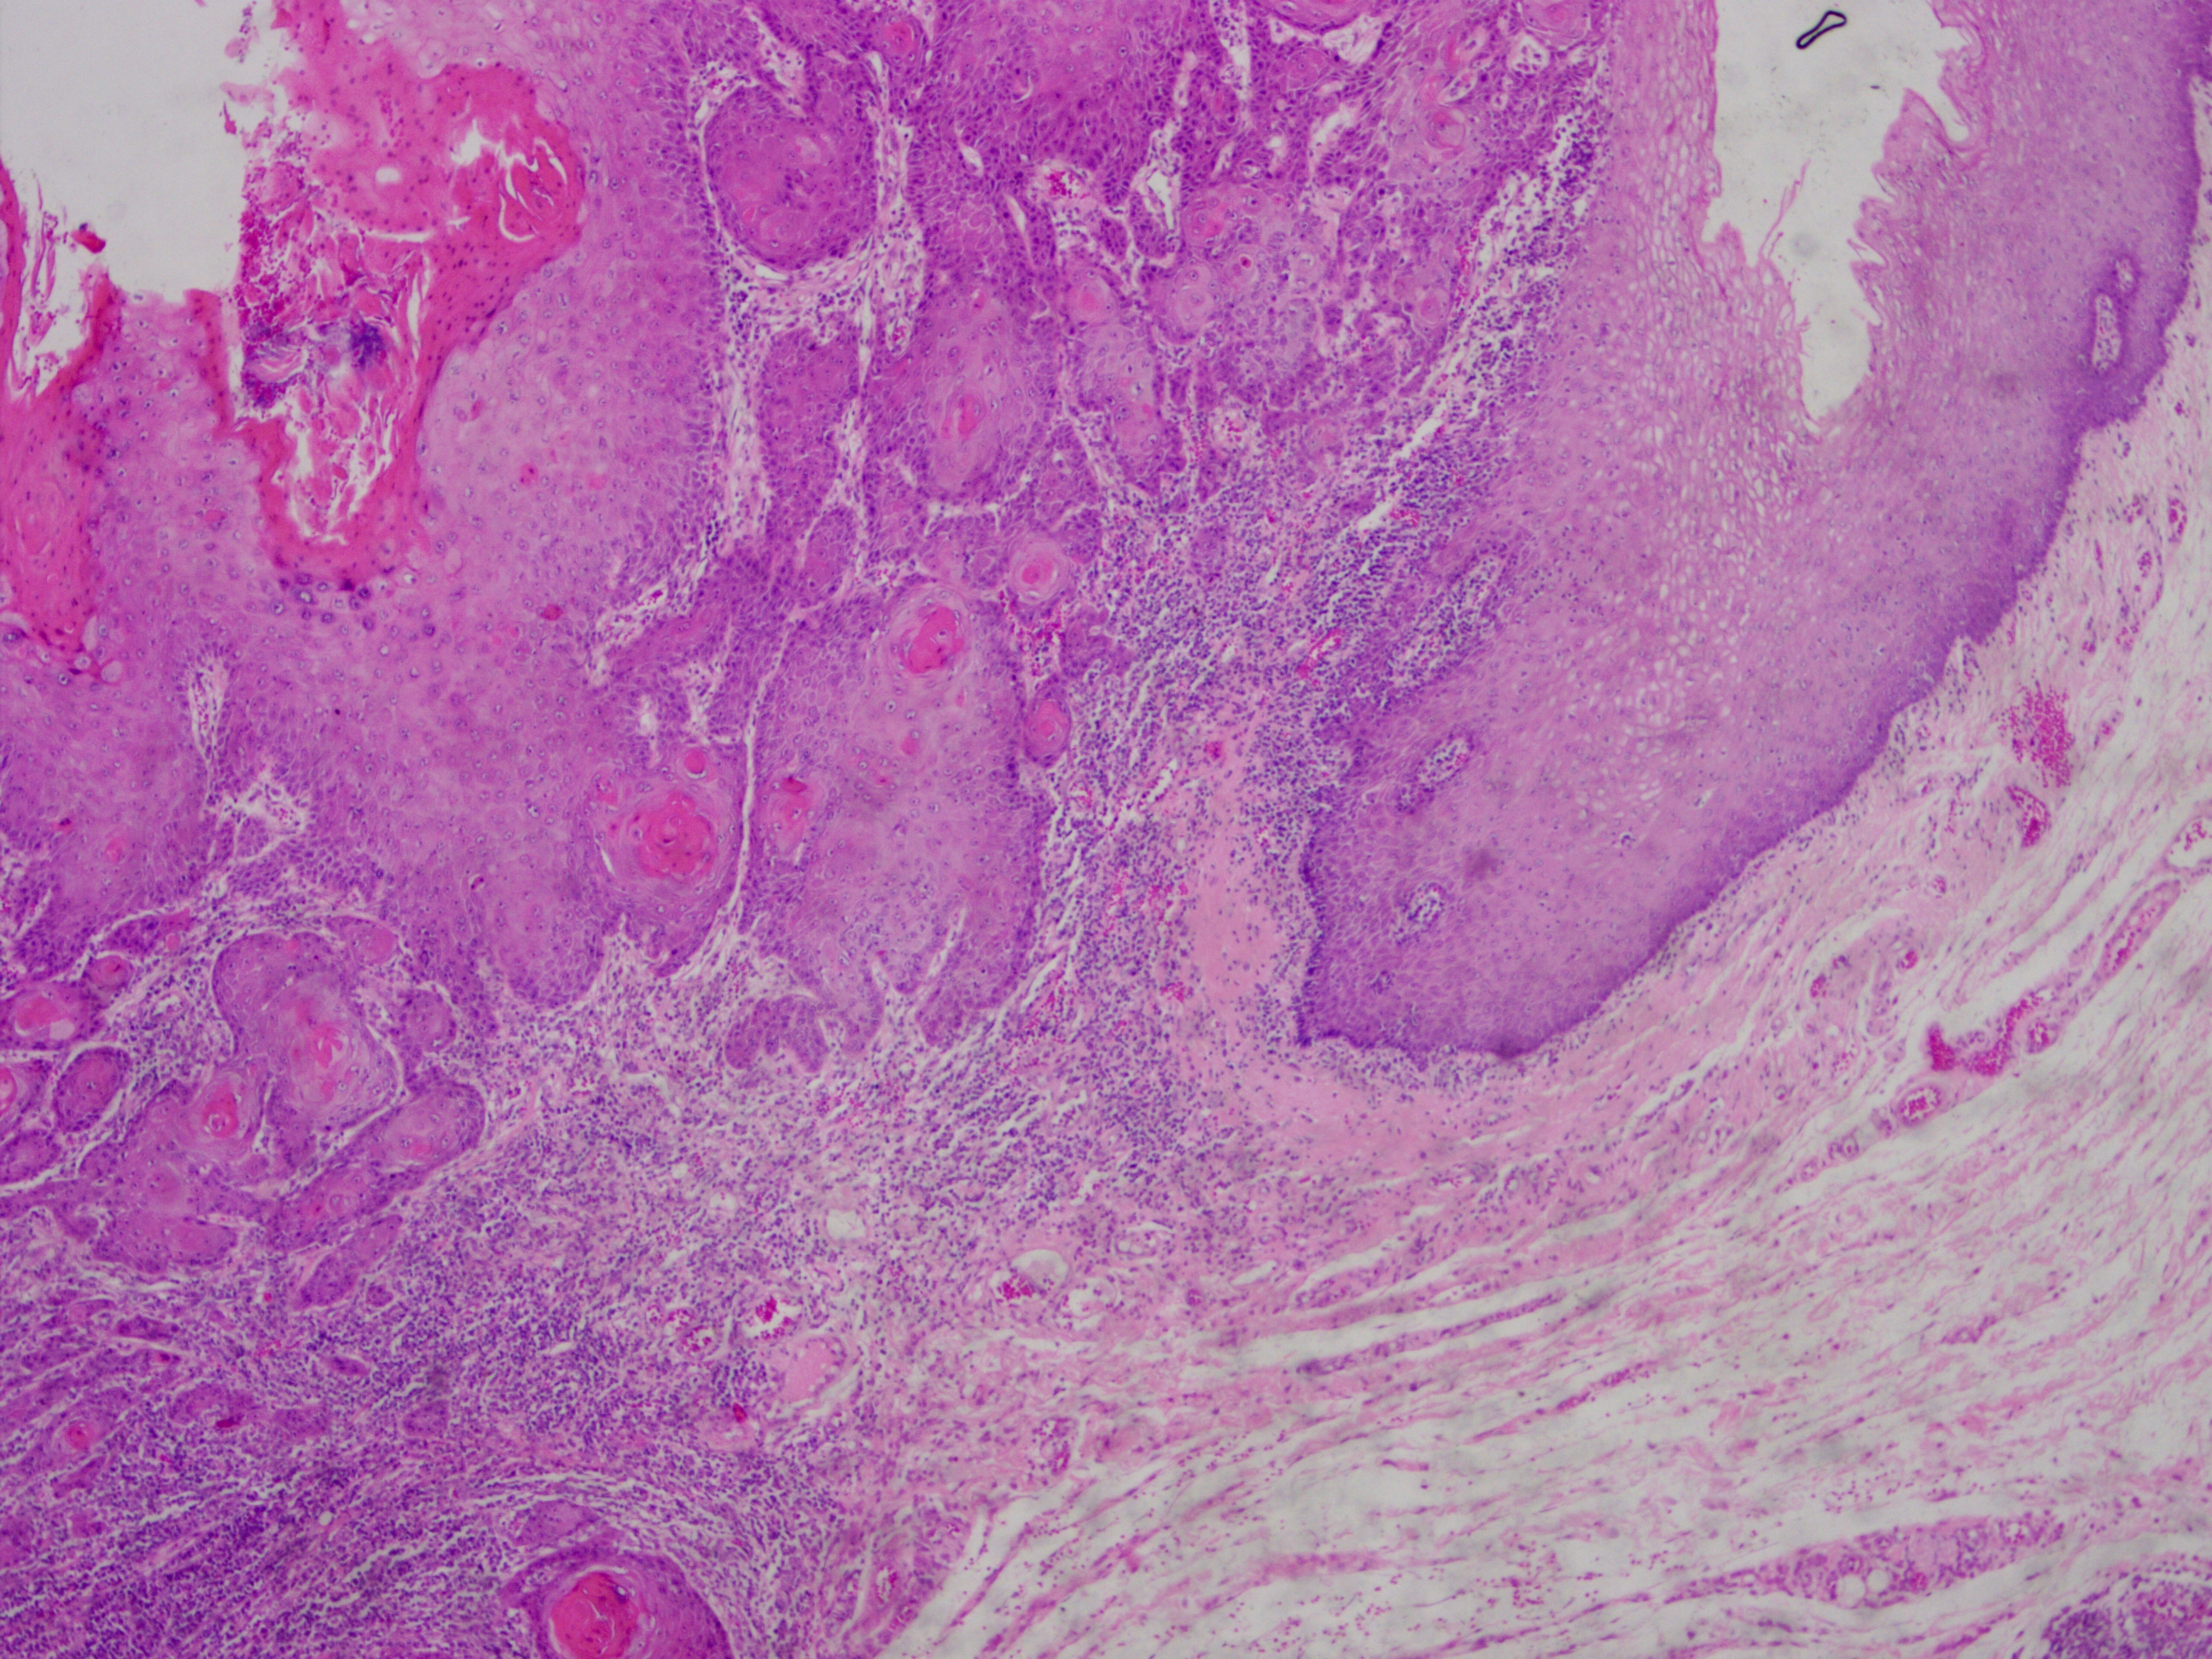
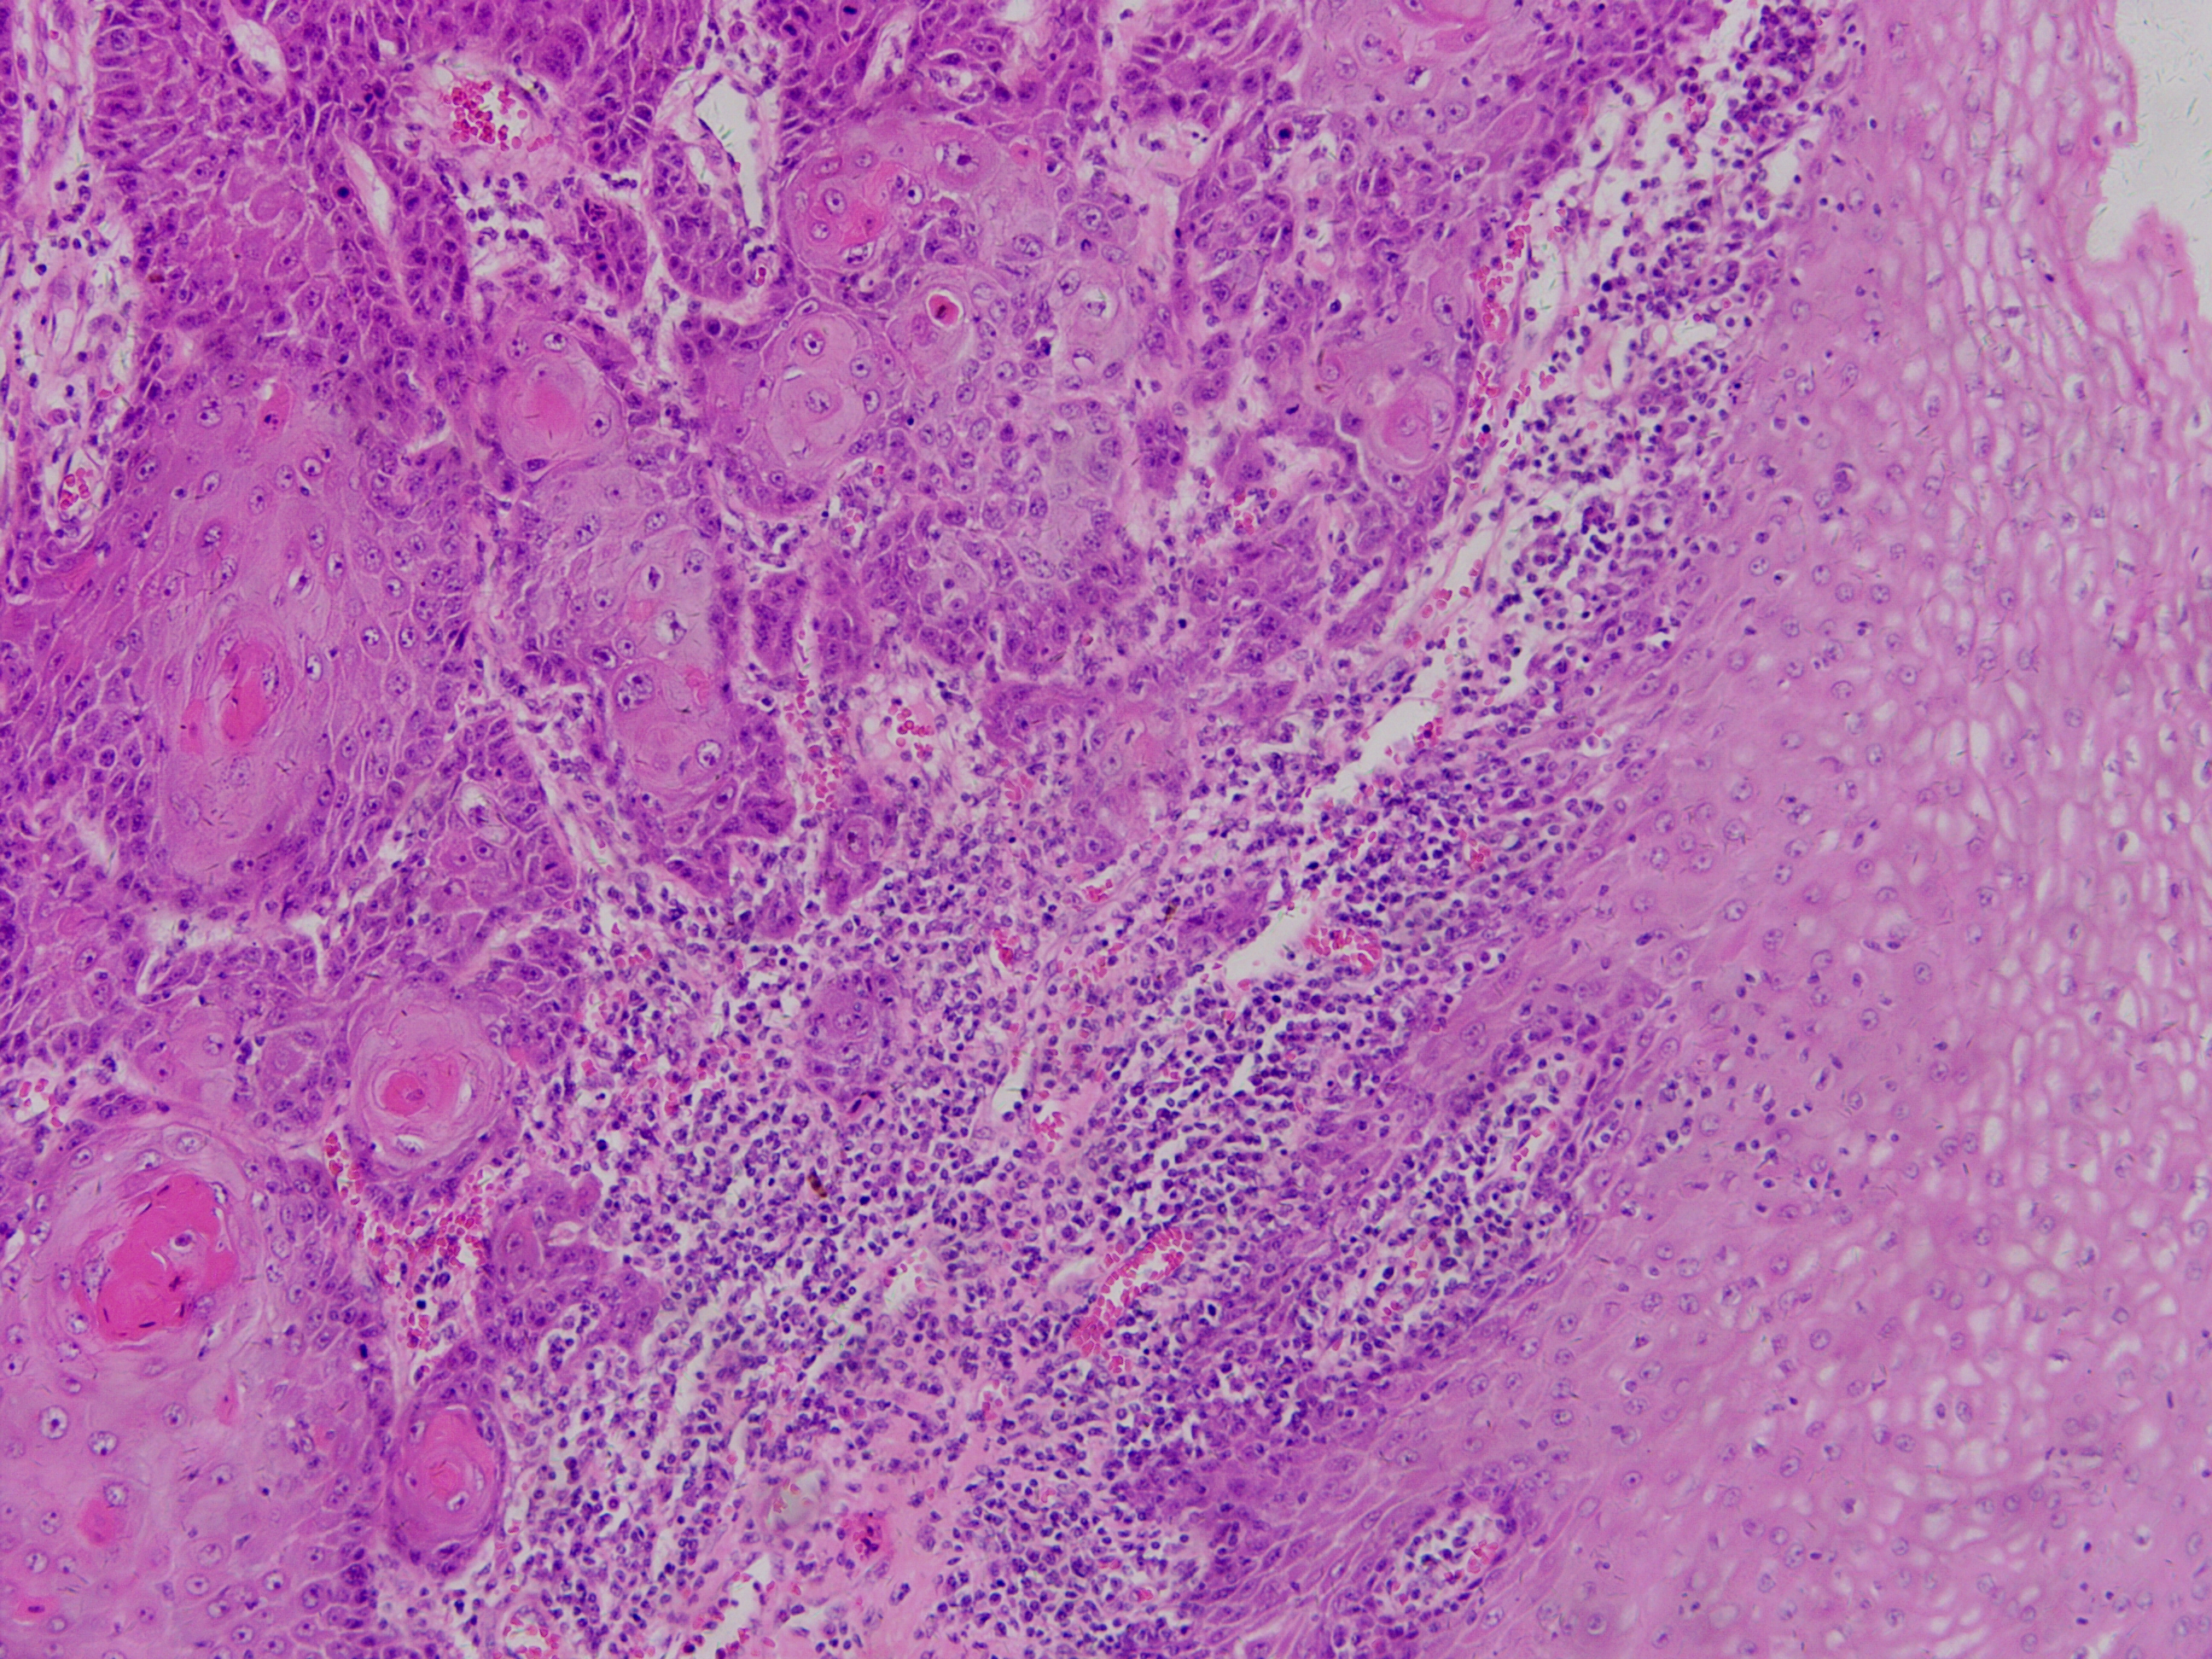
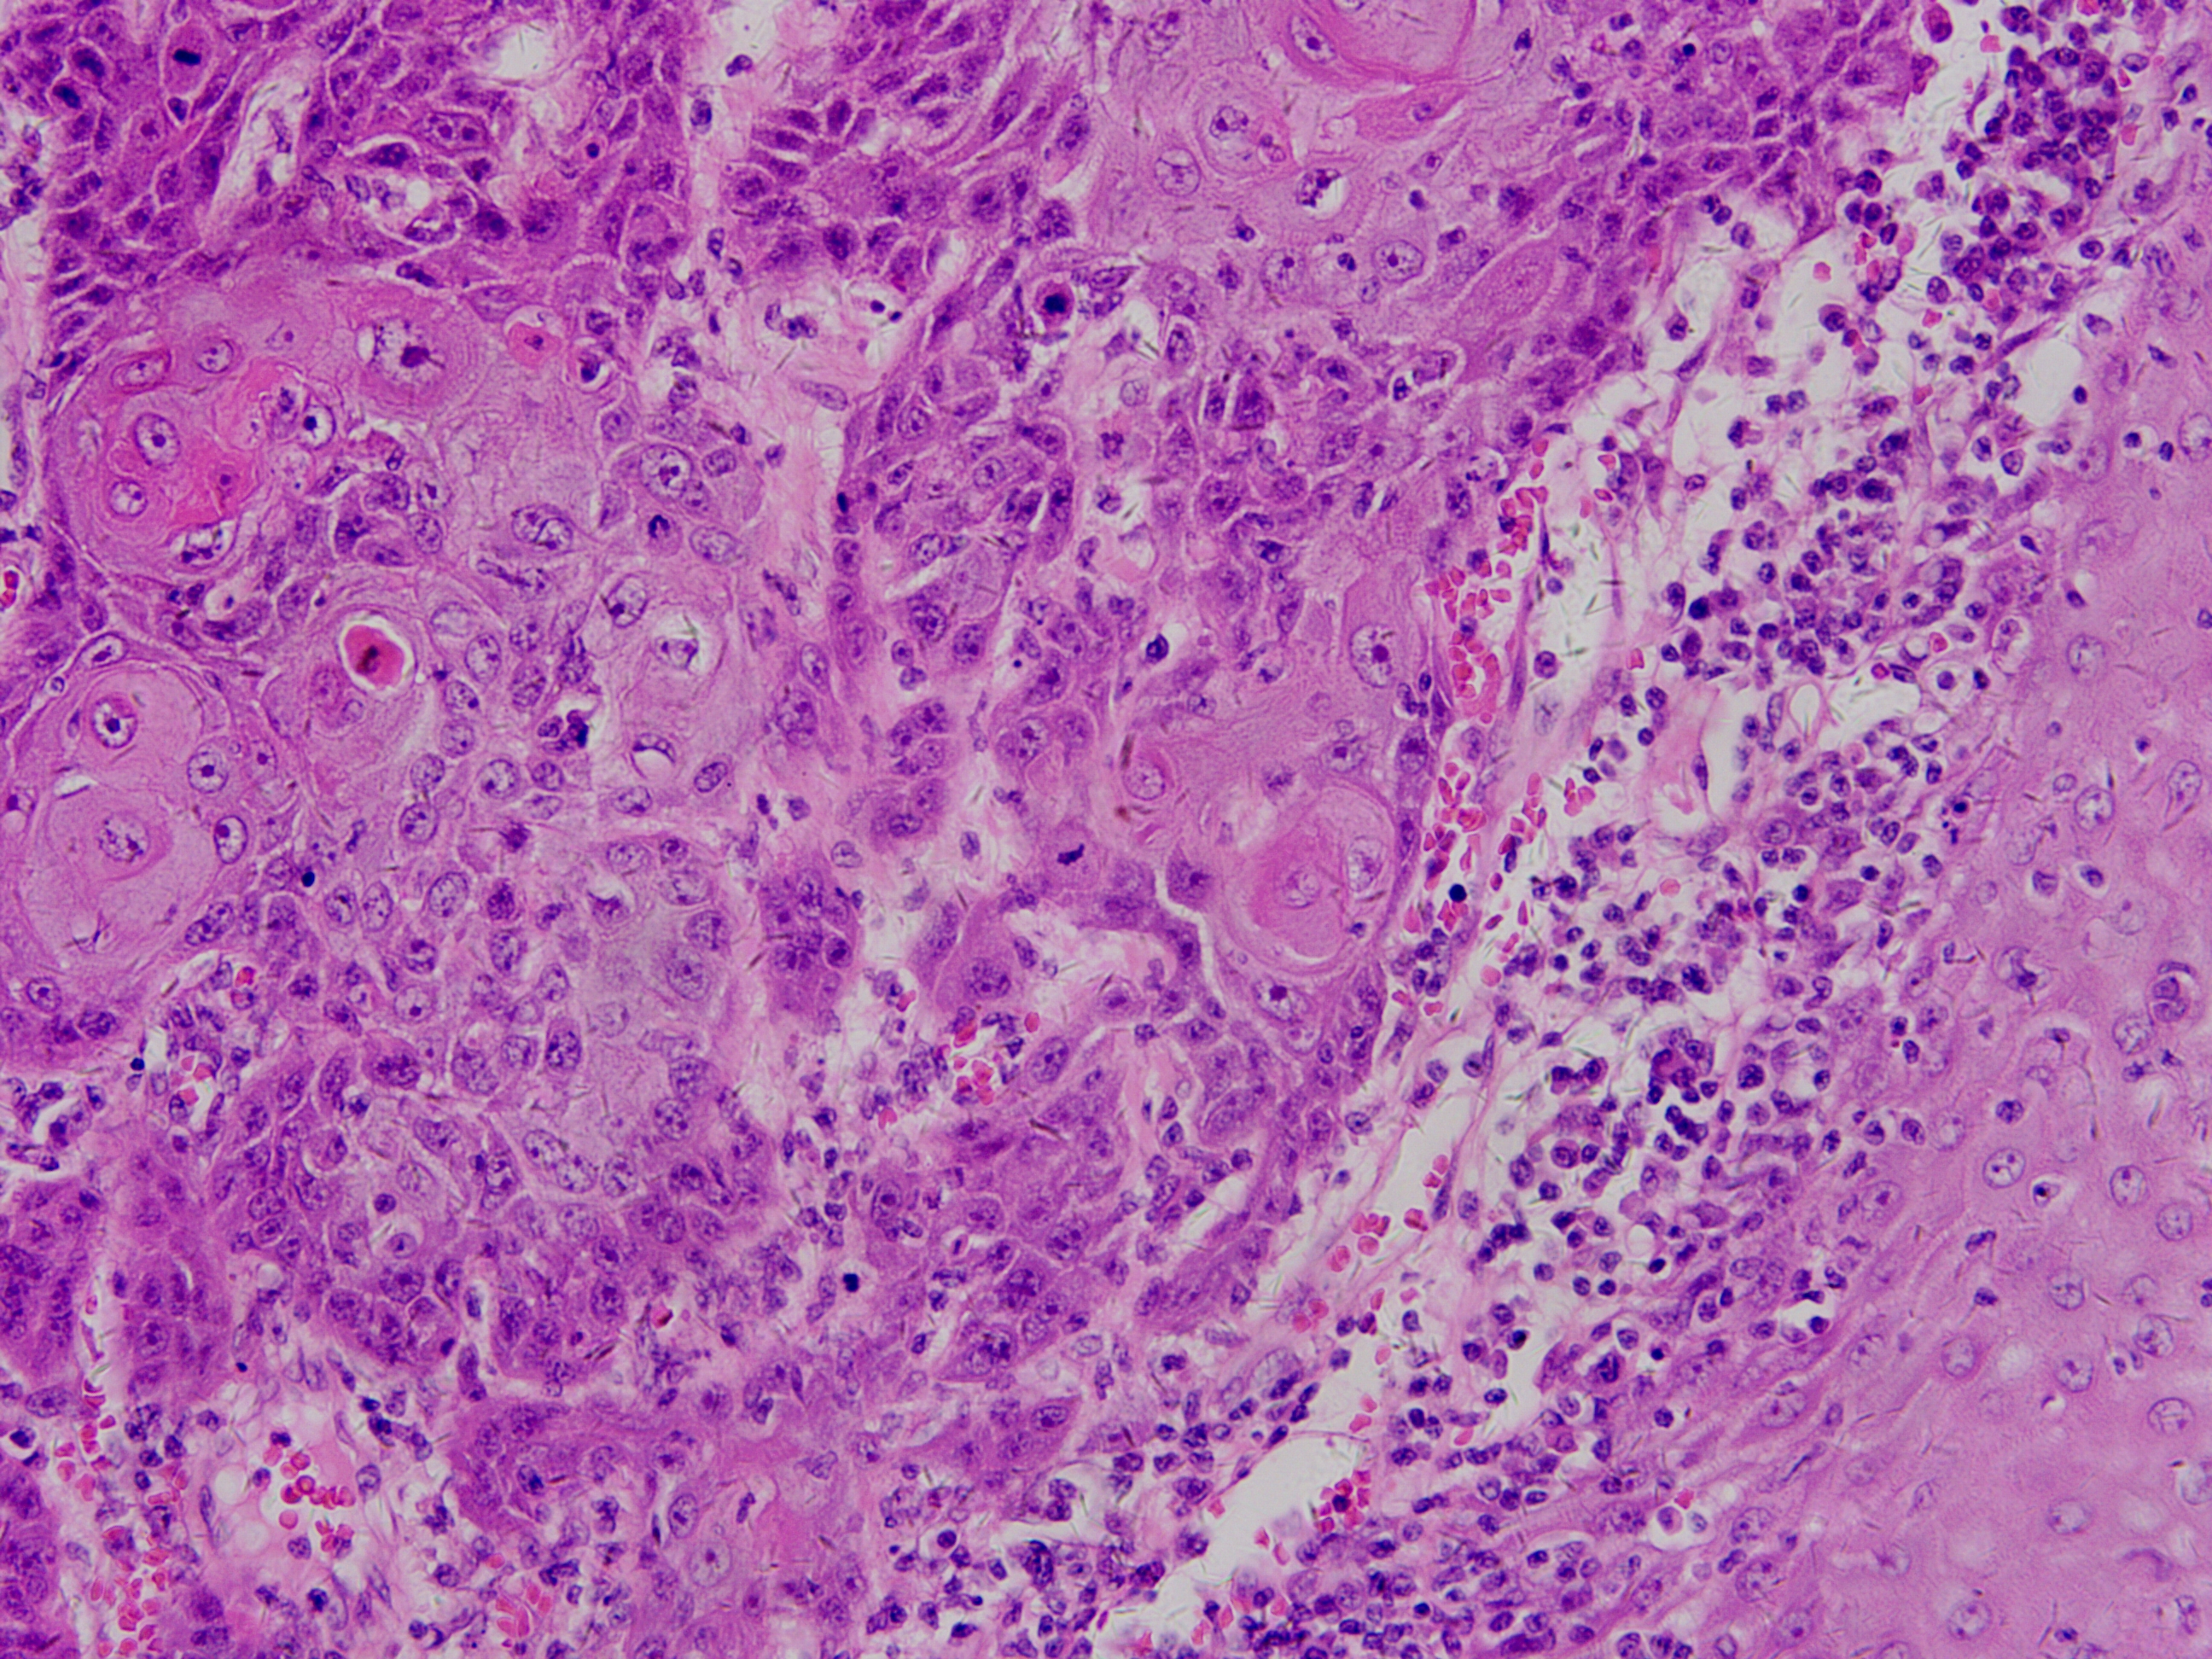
Histology of a lesion of the mouth or throat (H&E). The pathologist photographed the tumor at ×40, ×100 and ×200, in that order.
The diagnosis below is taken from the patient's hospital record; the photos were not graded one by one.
{"diagnosis": "squamous cell carcinoma", "differentiation": "well differentiated"}